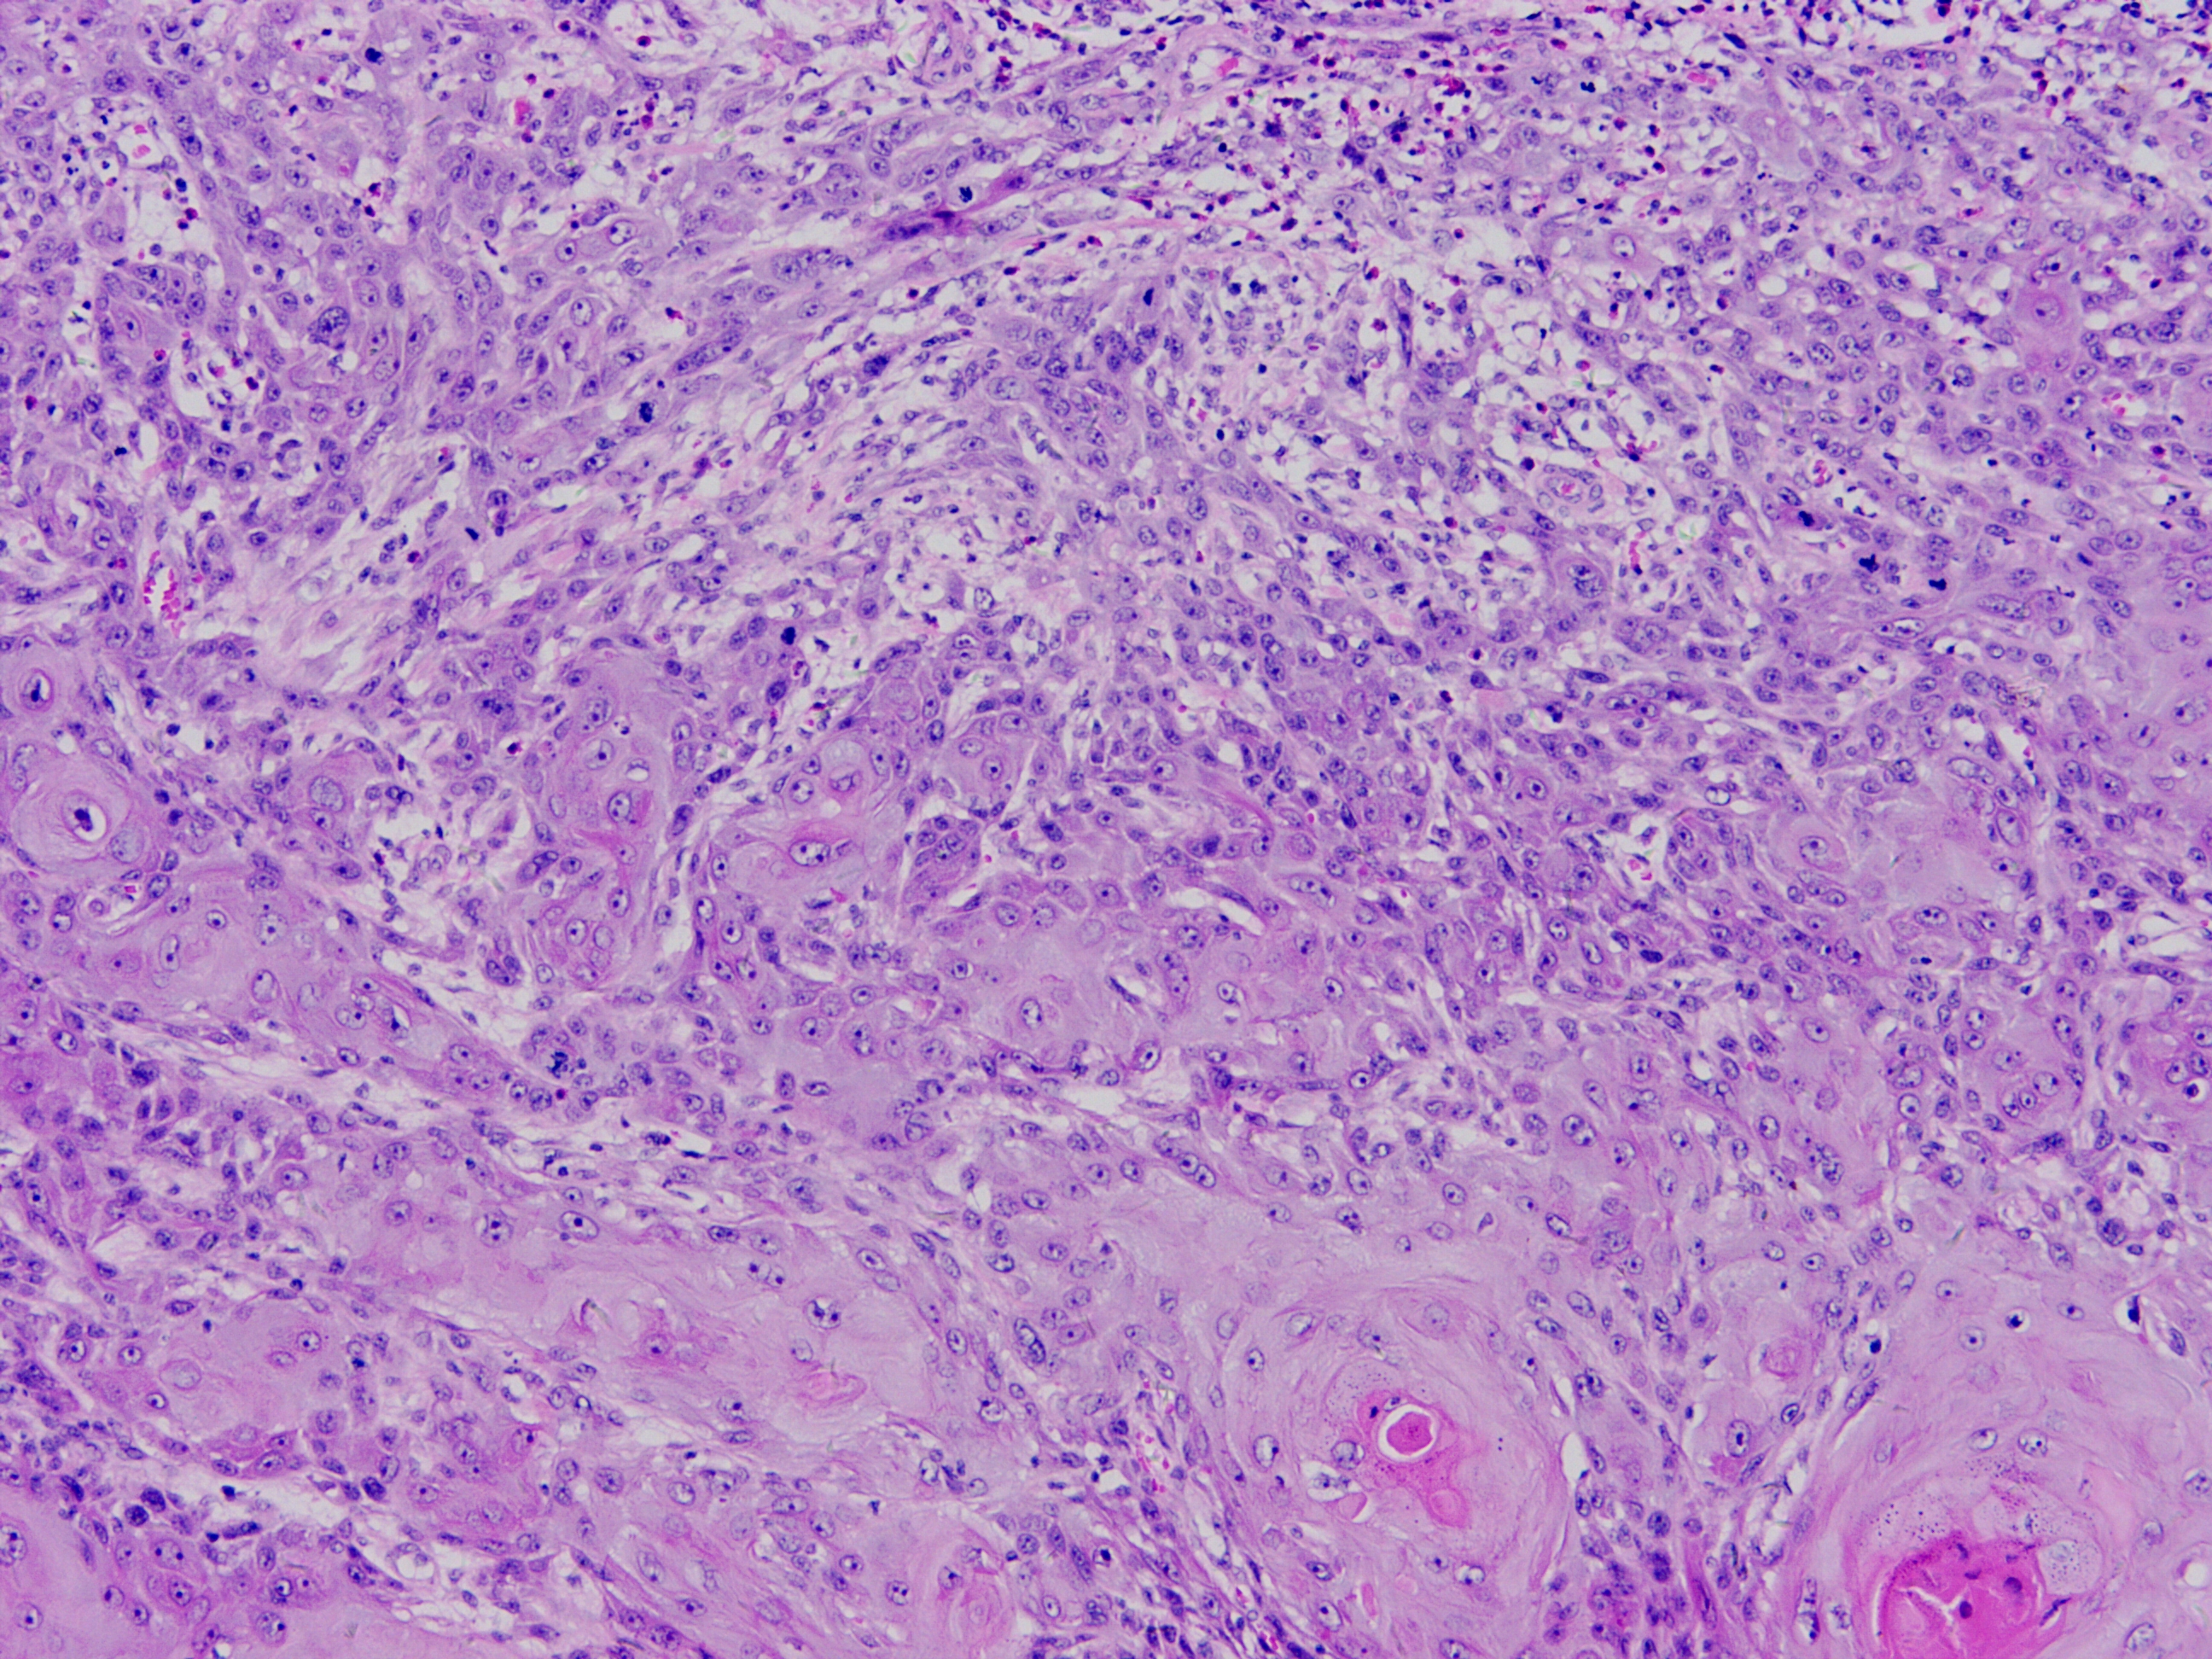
View 1: 10× objective.
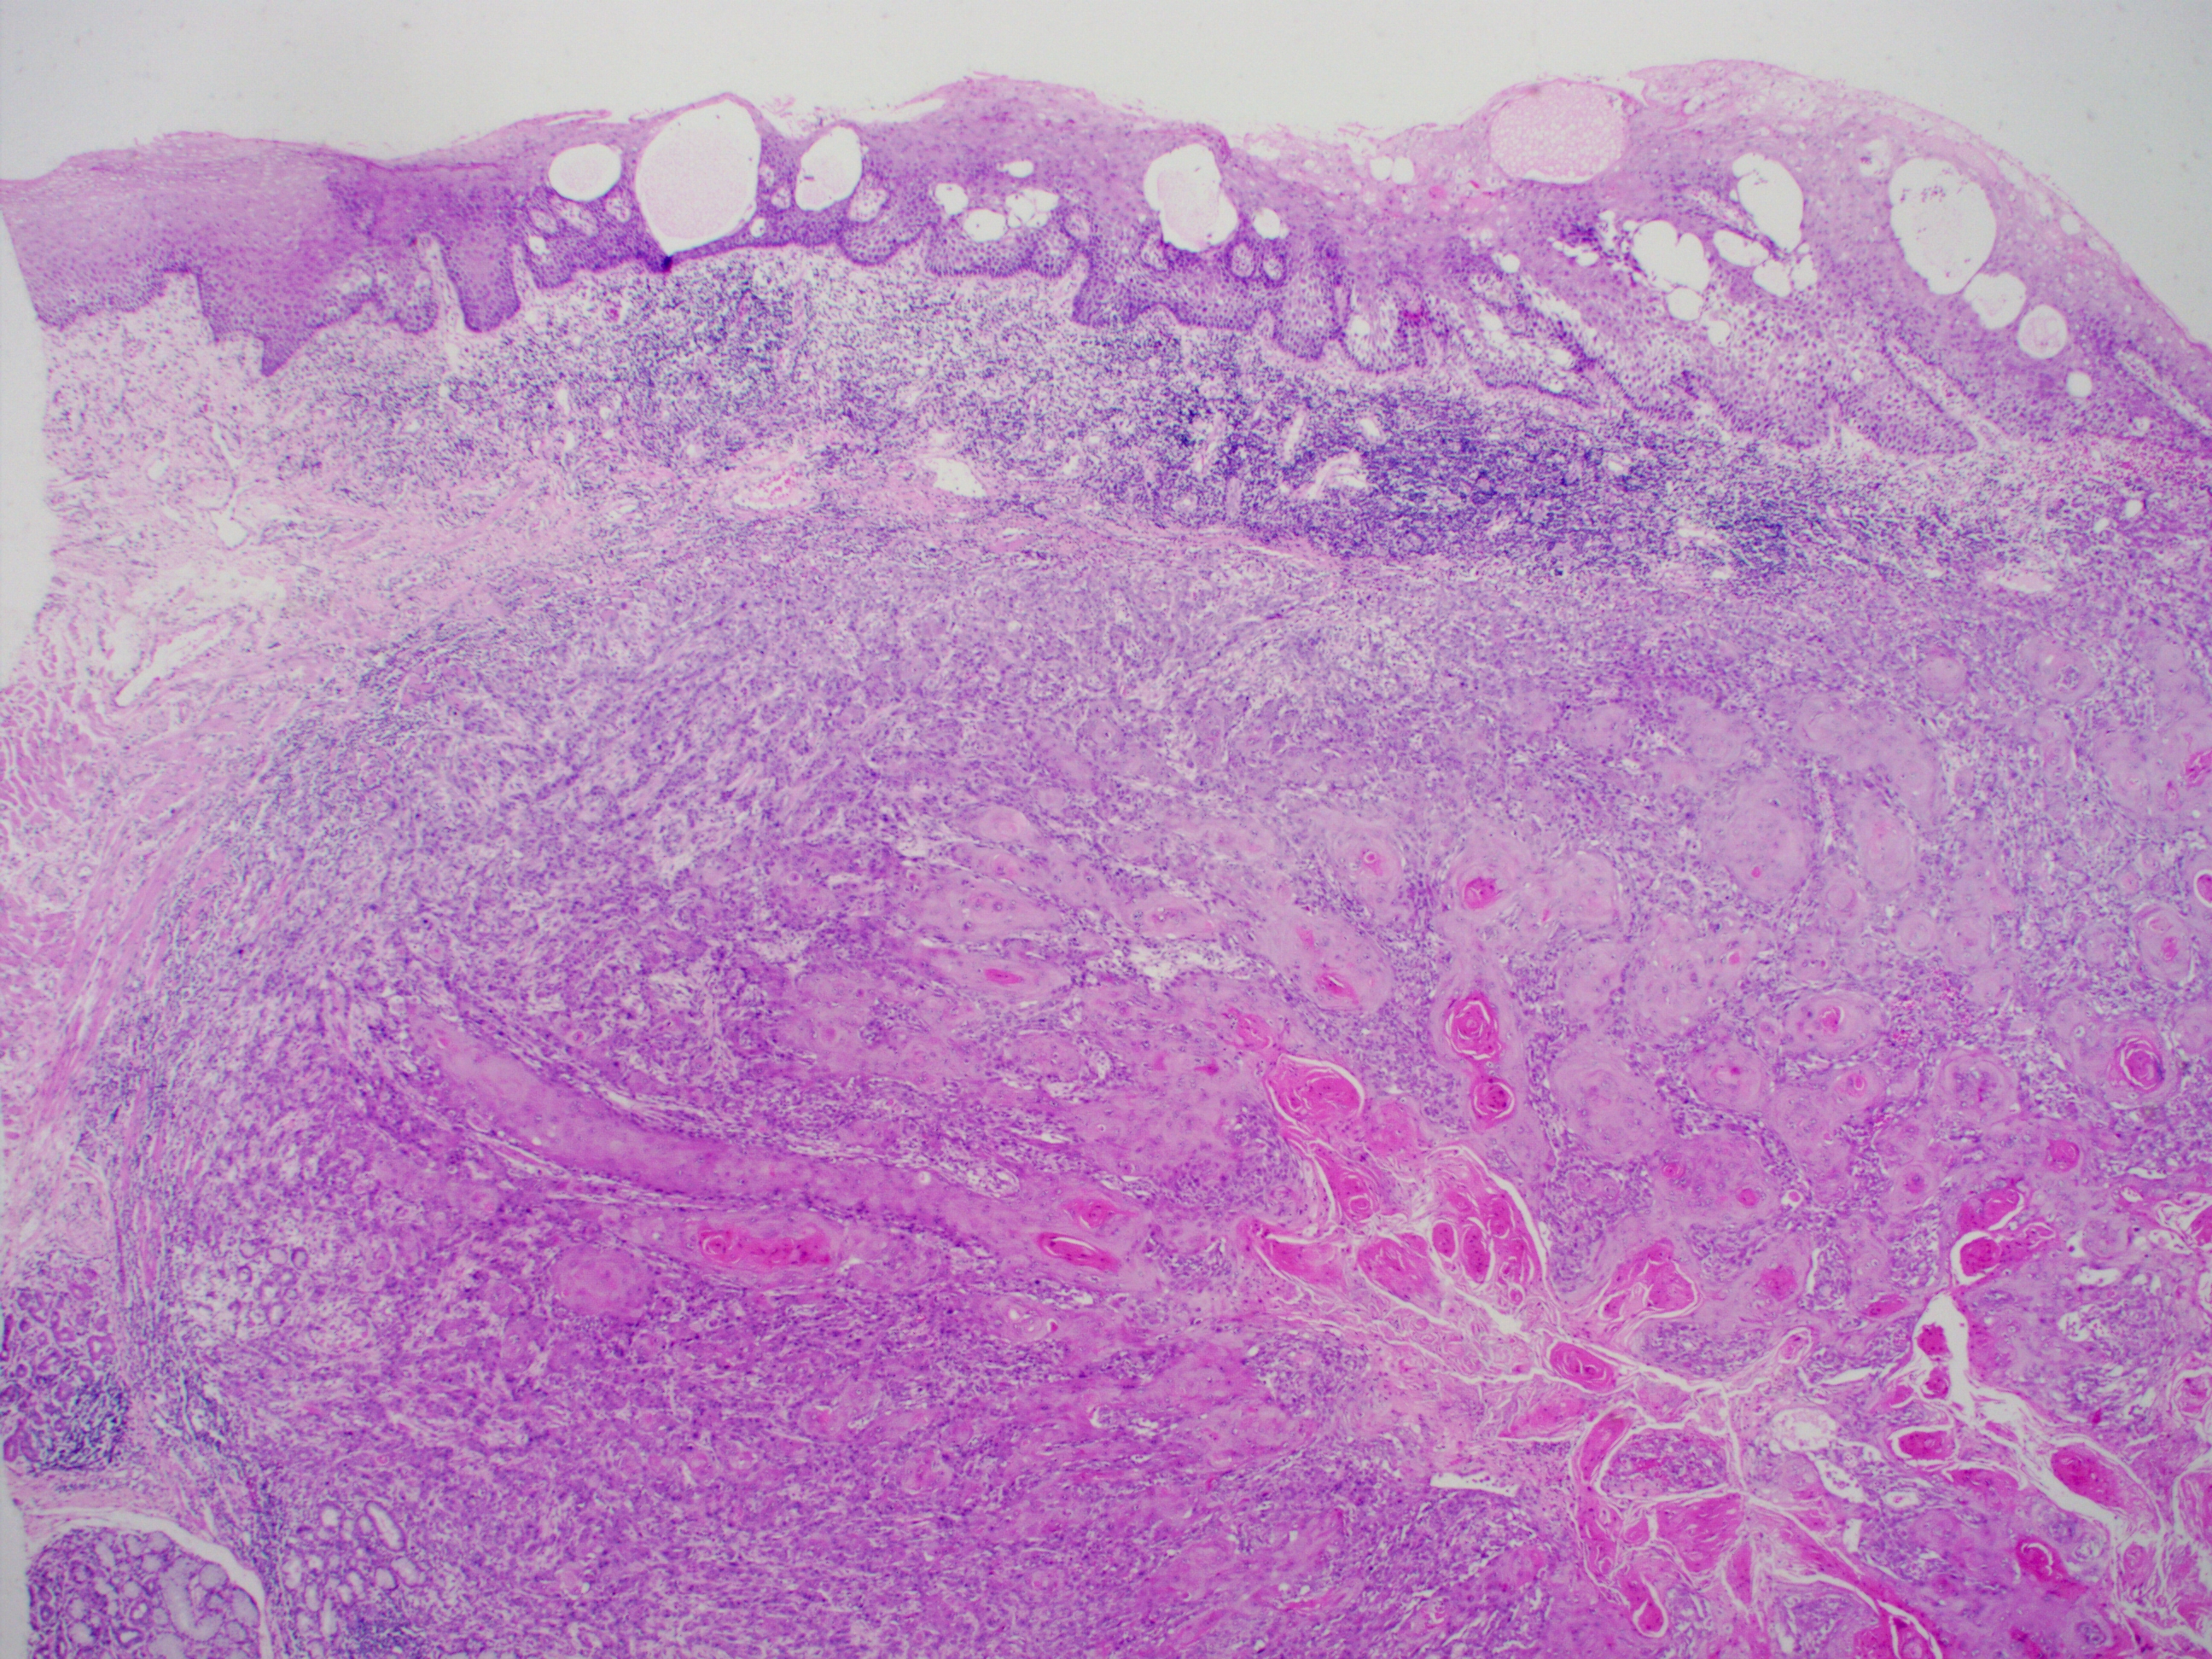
View 2: 2× objective.
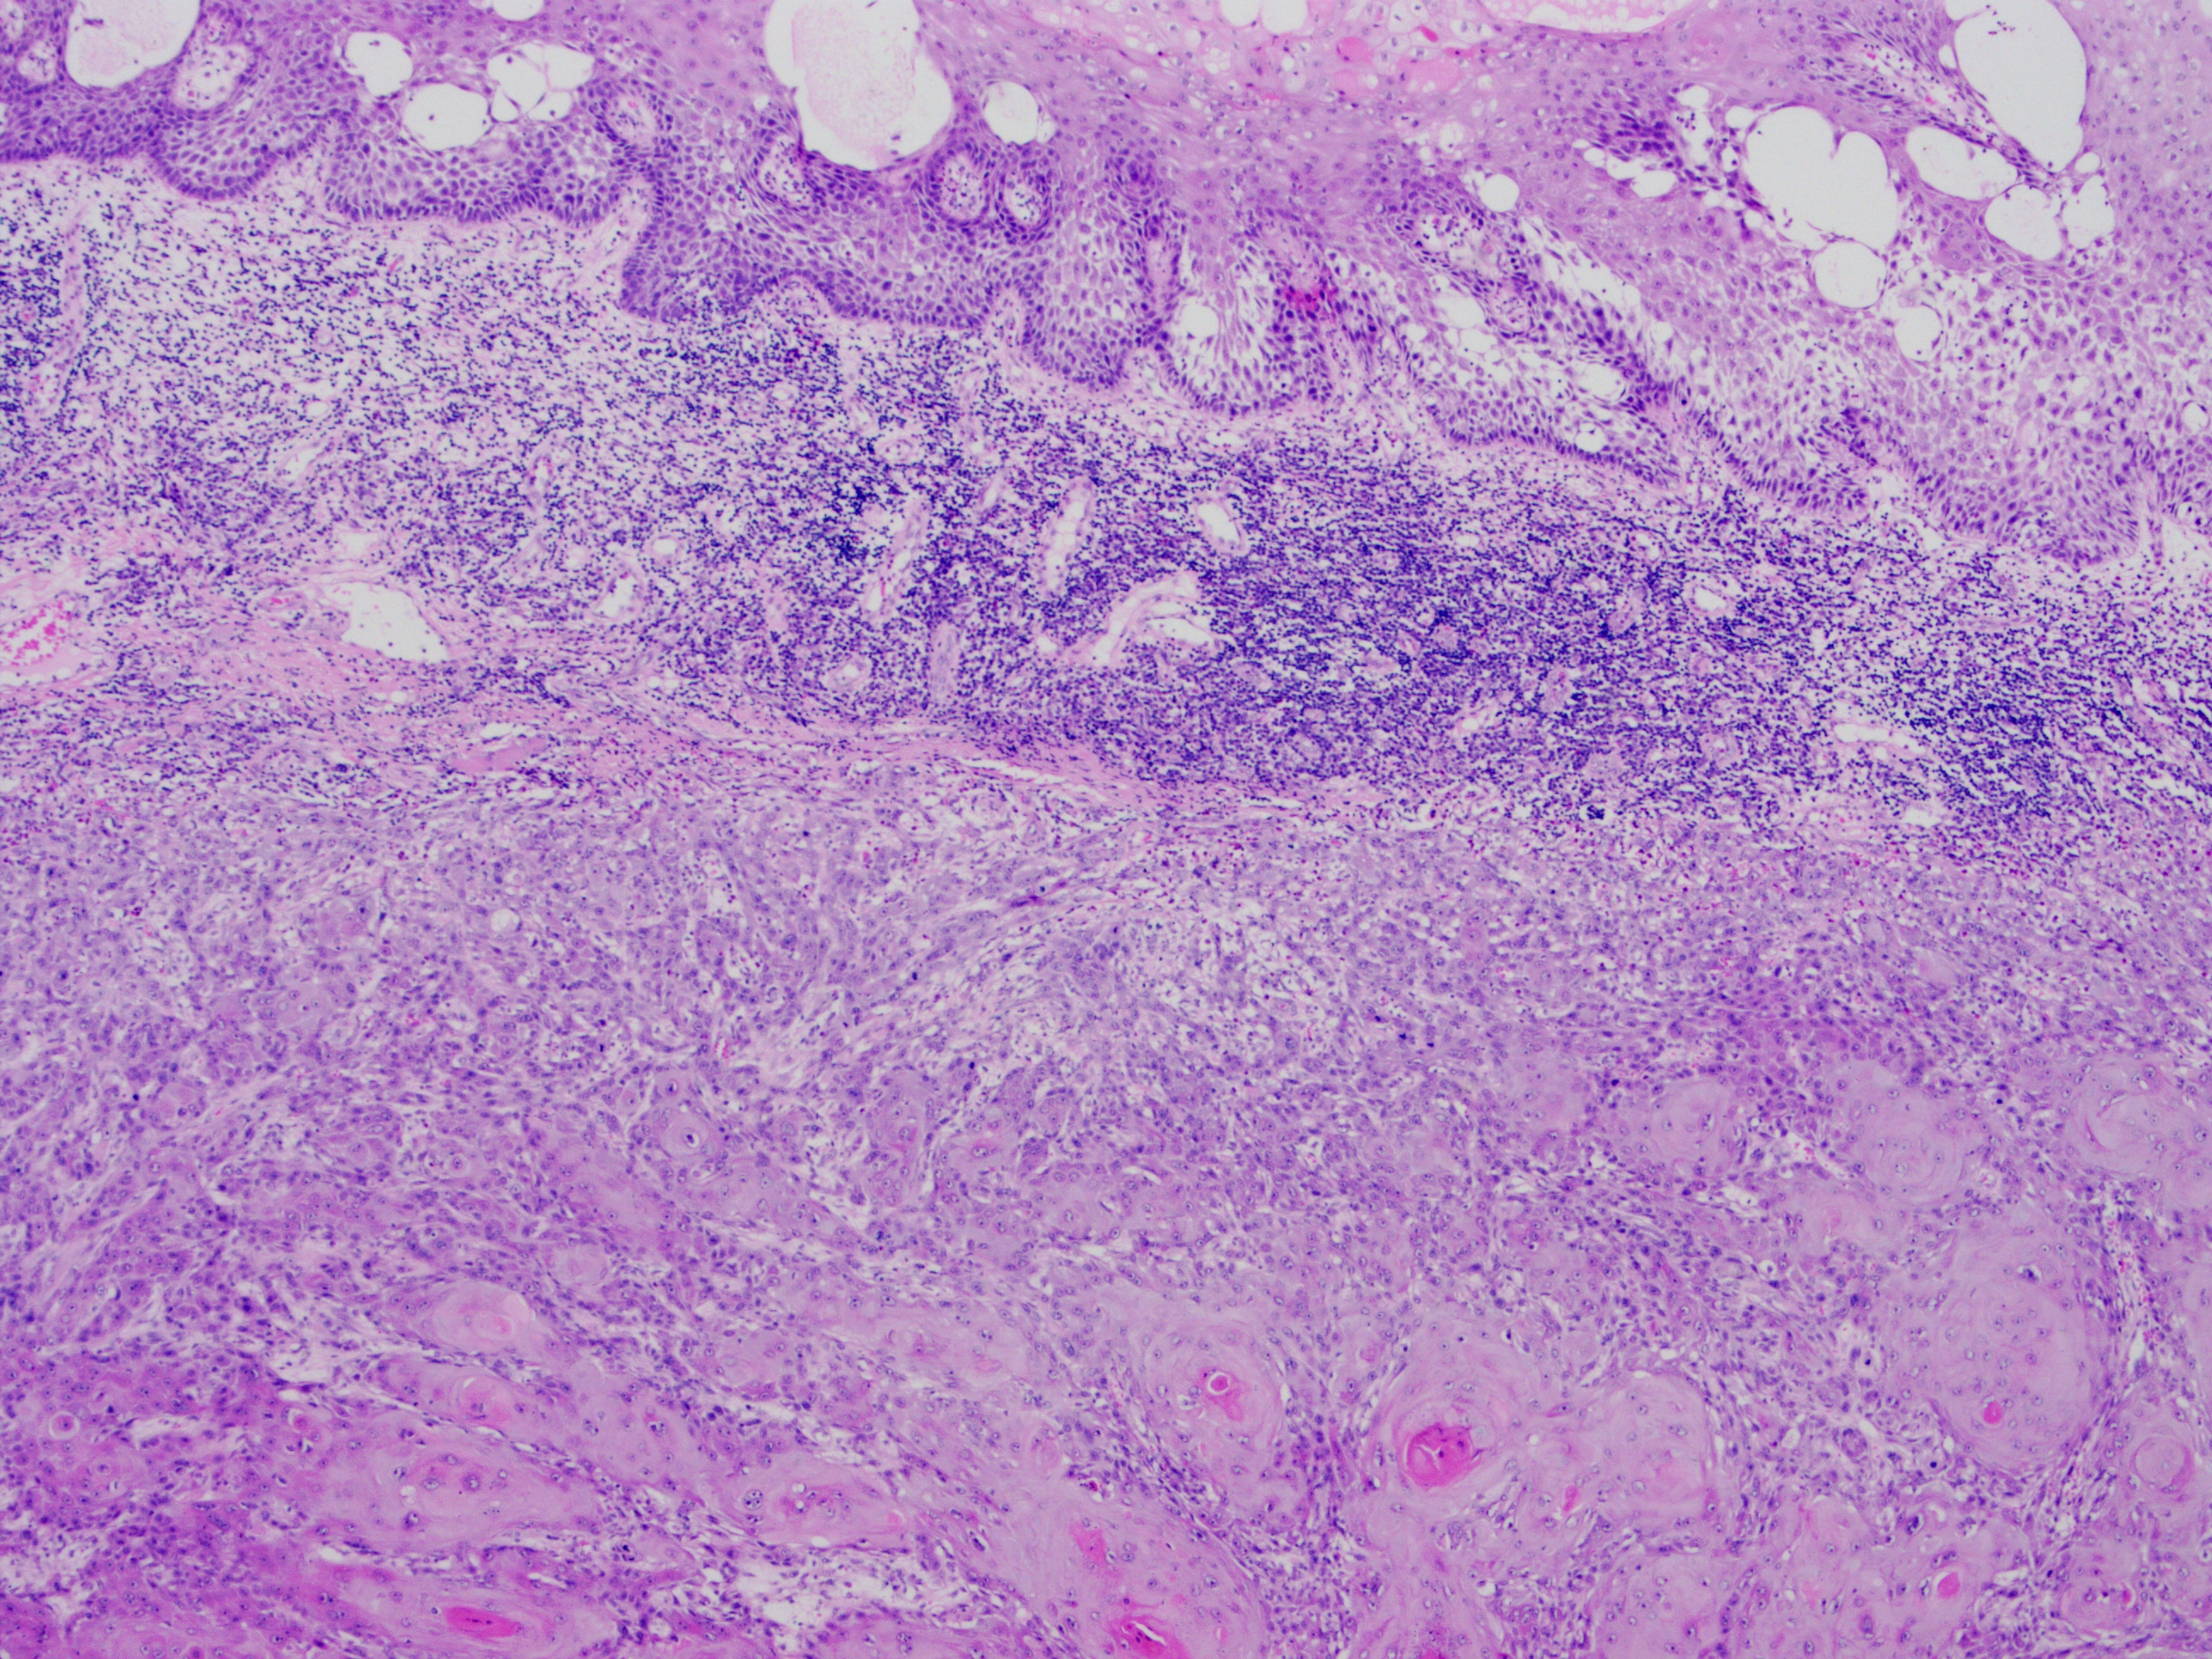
View 3: 4× objective.
H&E-stained tissue from a patient who had surgery for a lesion of the tongue. The photos show the tumor.
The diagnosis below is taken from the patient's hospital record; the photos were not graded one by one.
The tumor was diagnosed as oral squamous cell carcinoma, well differentiated.